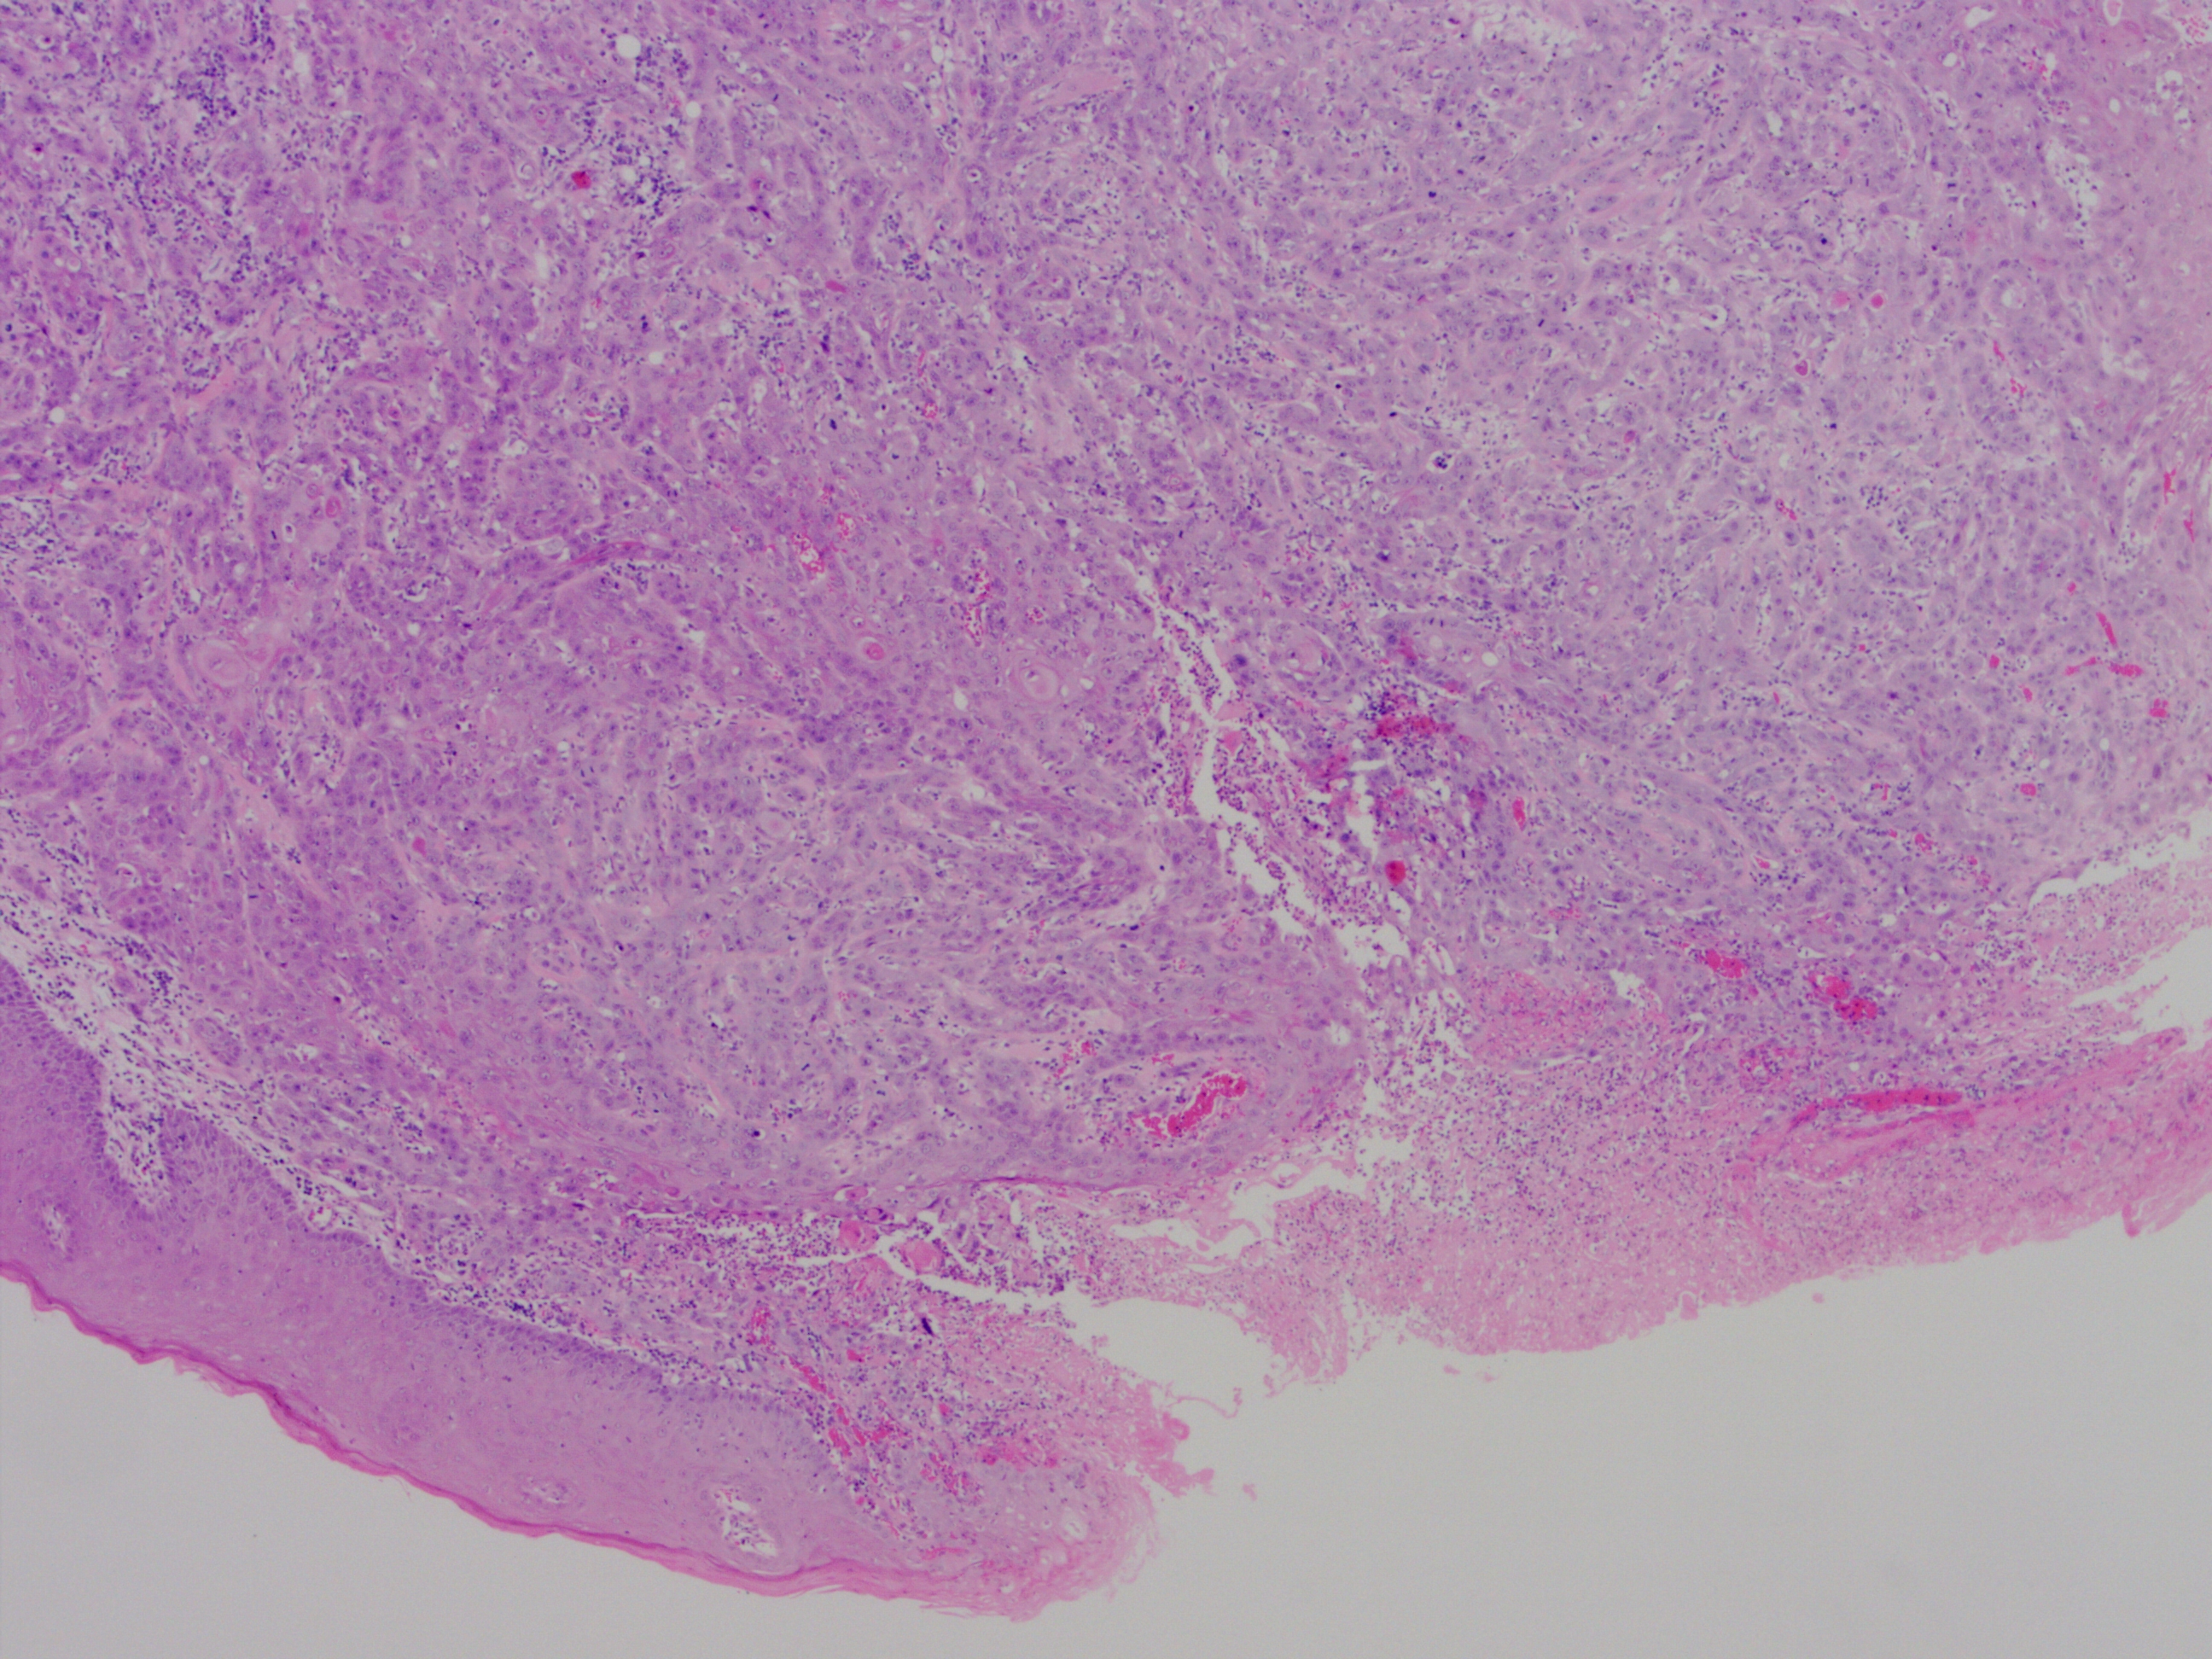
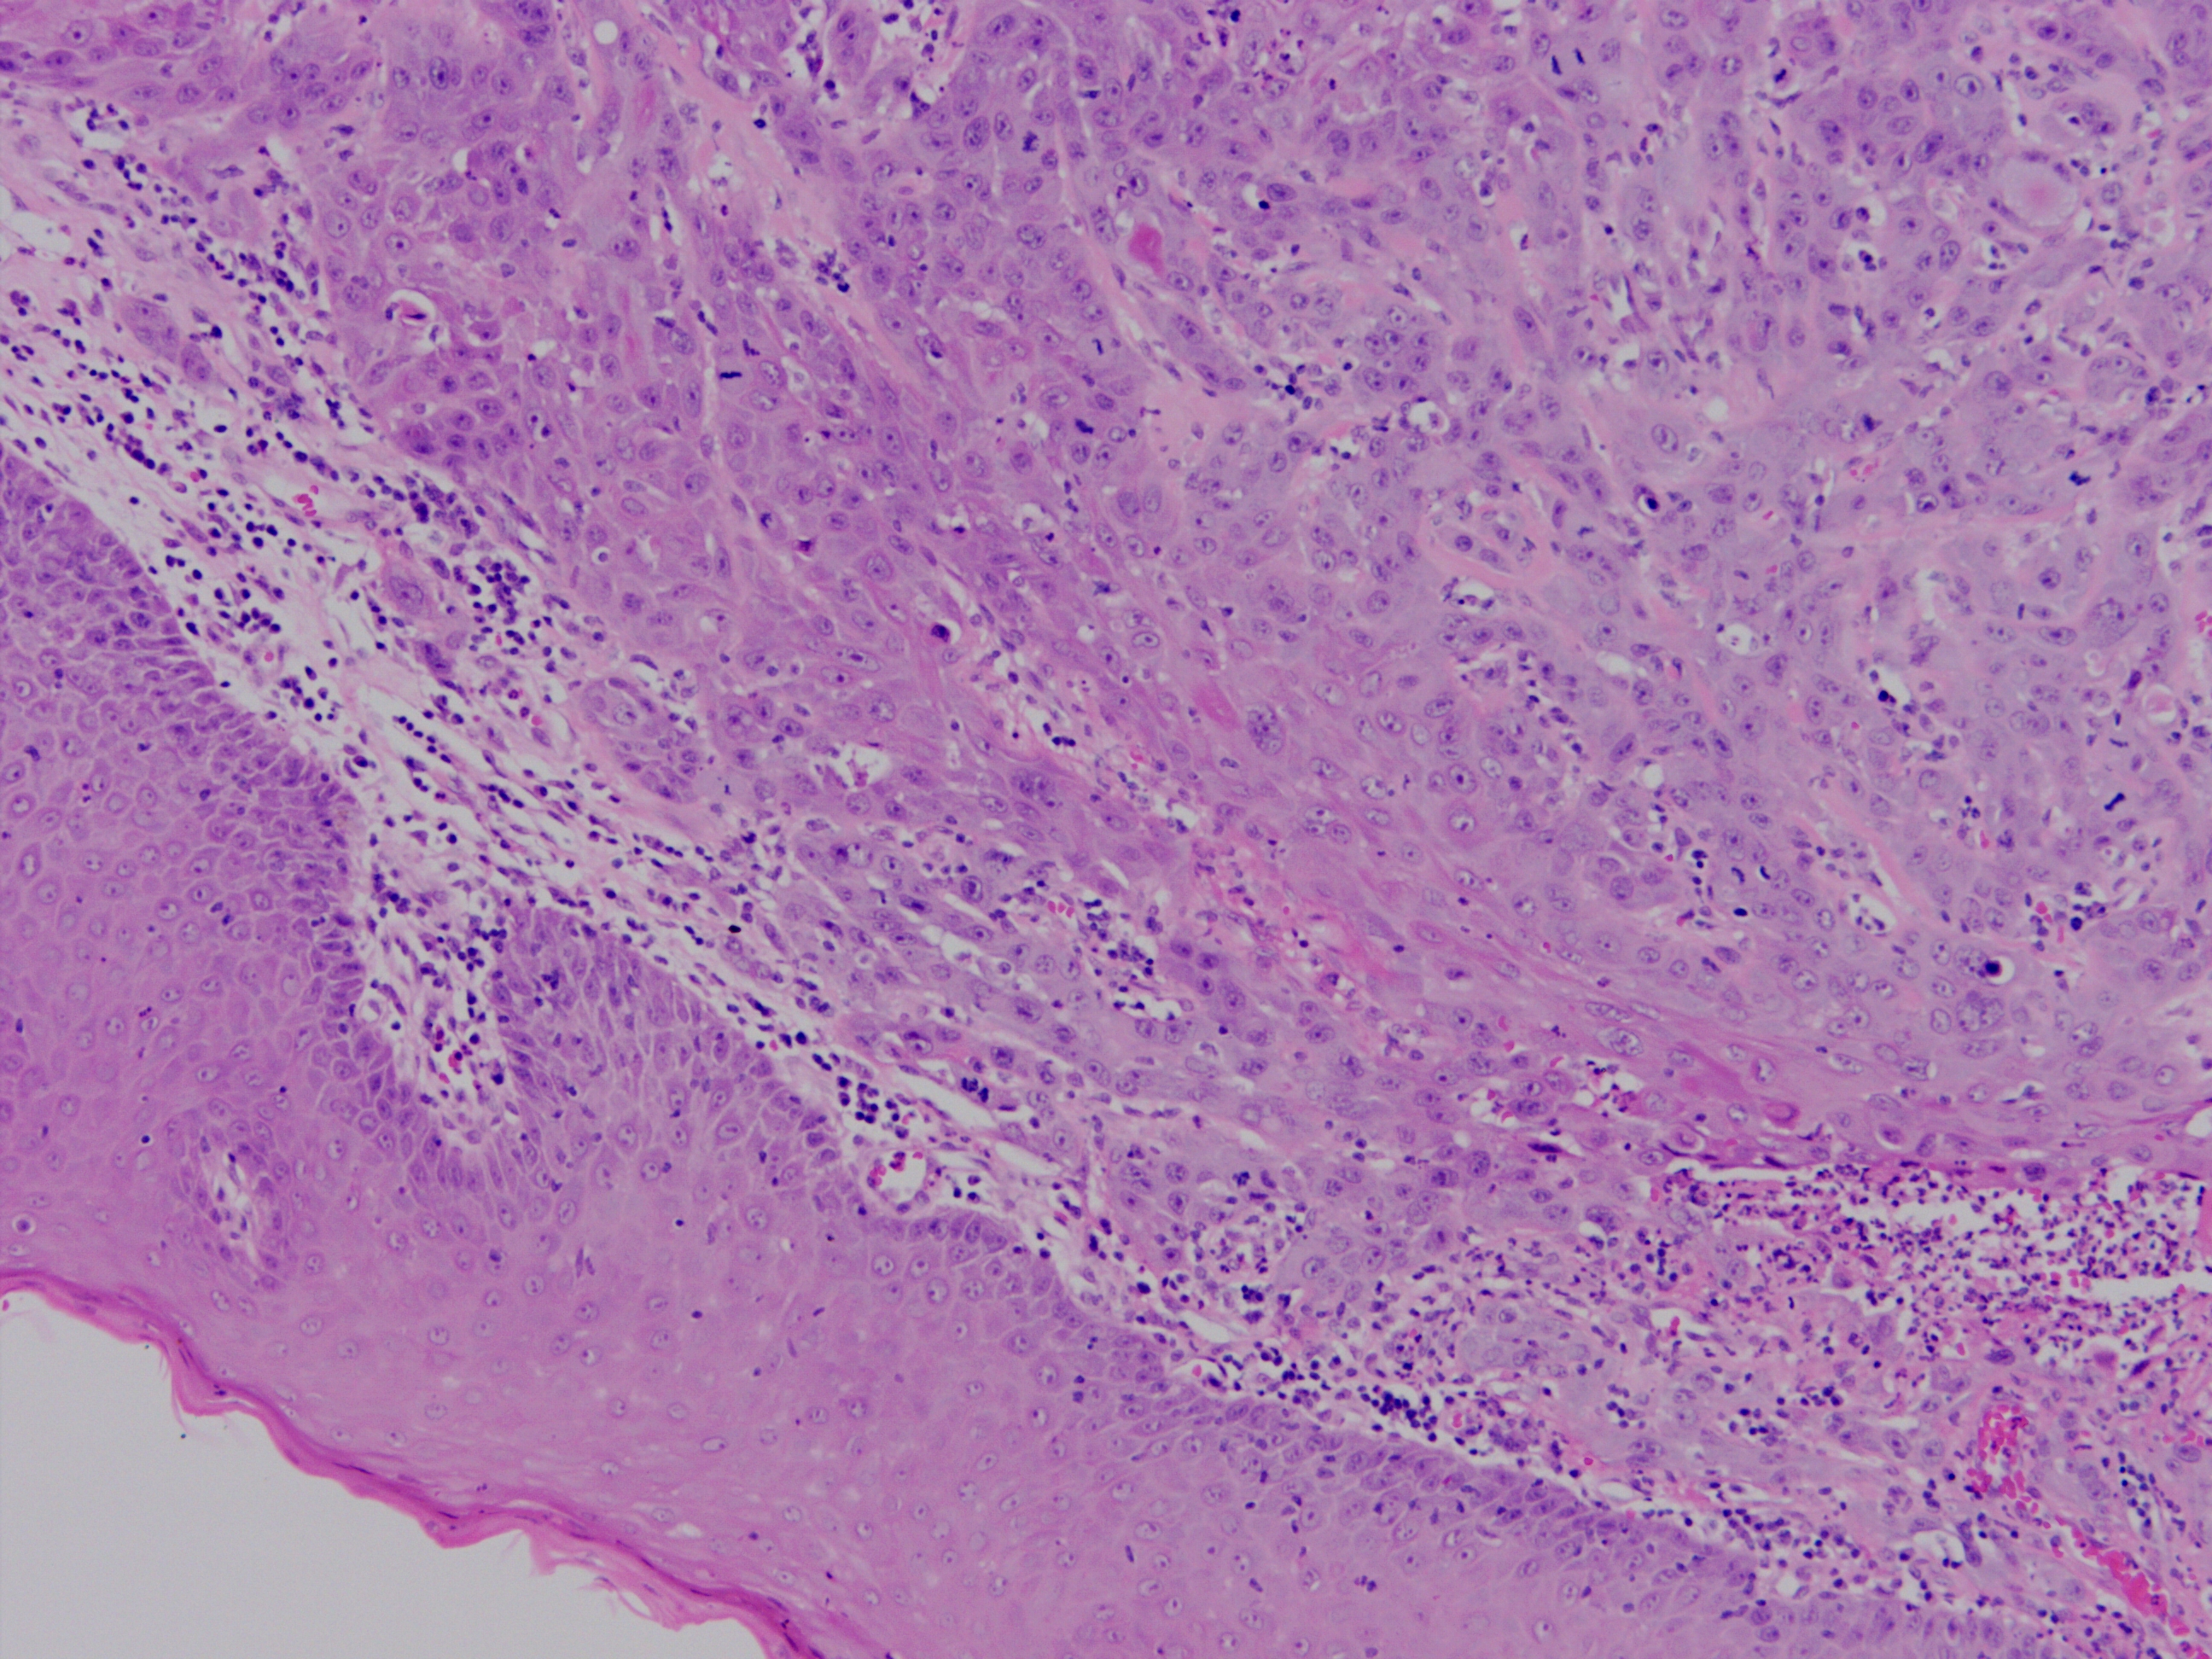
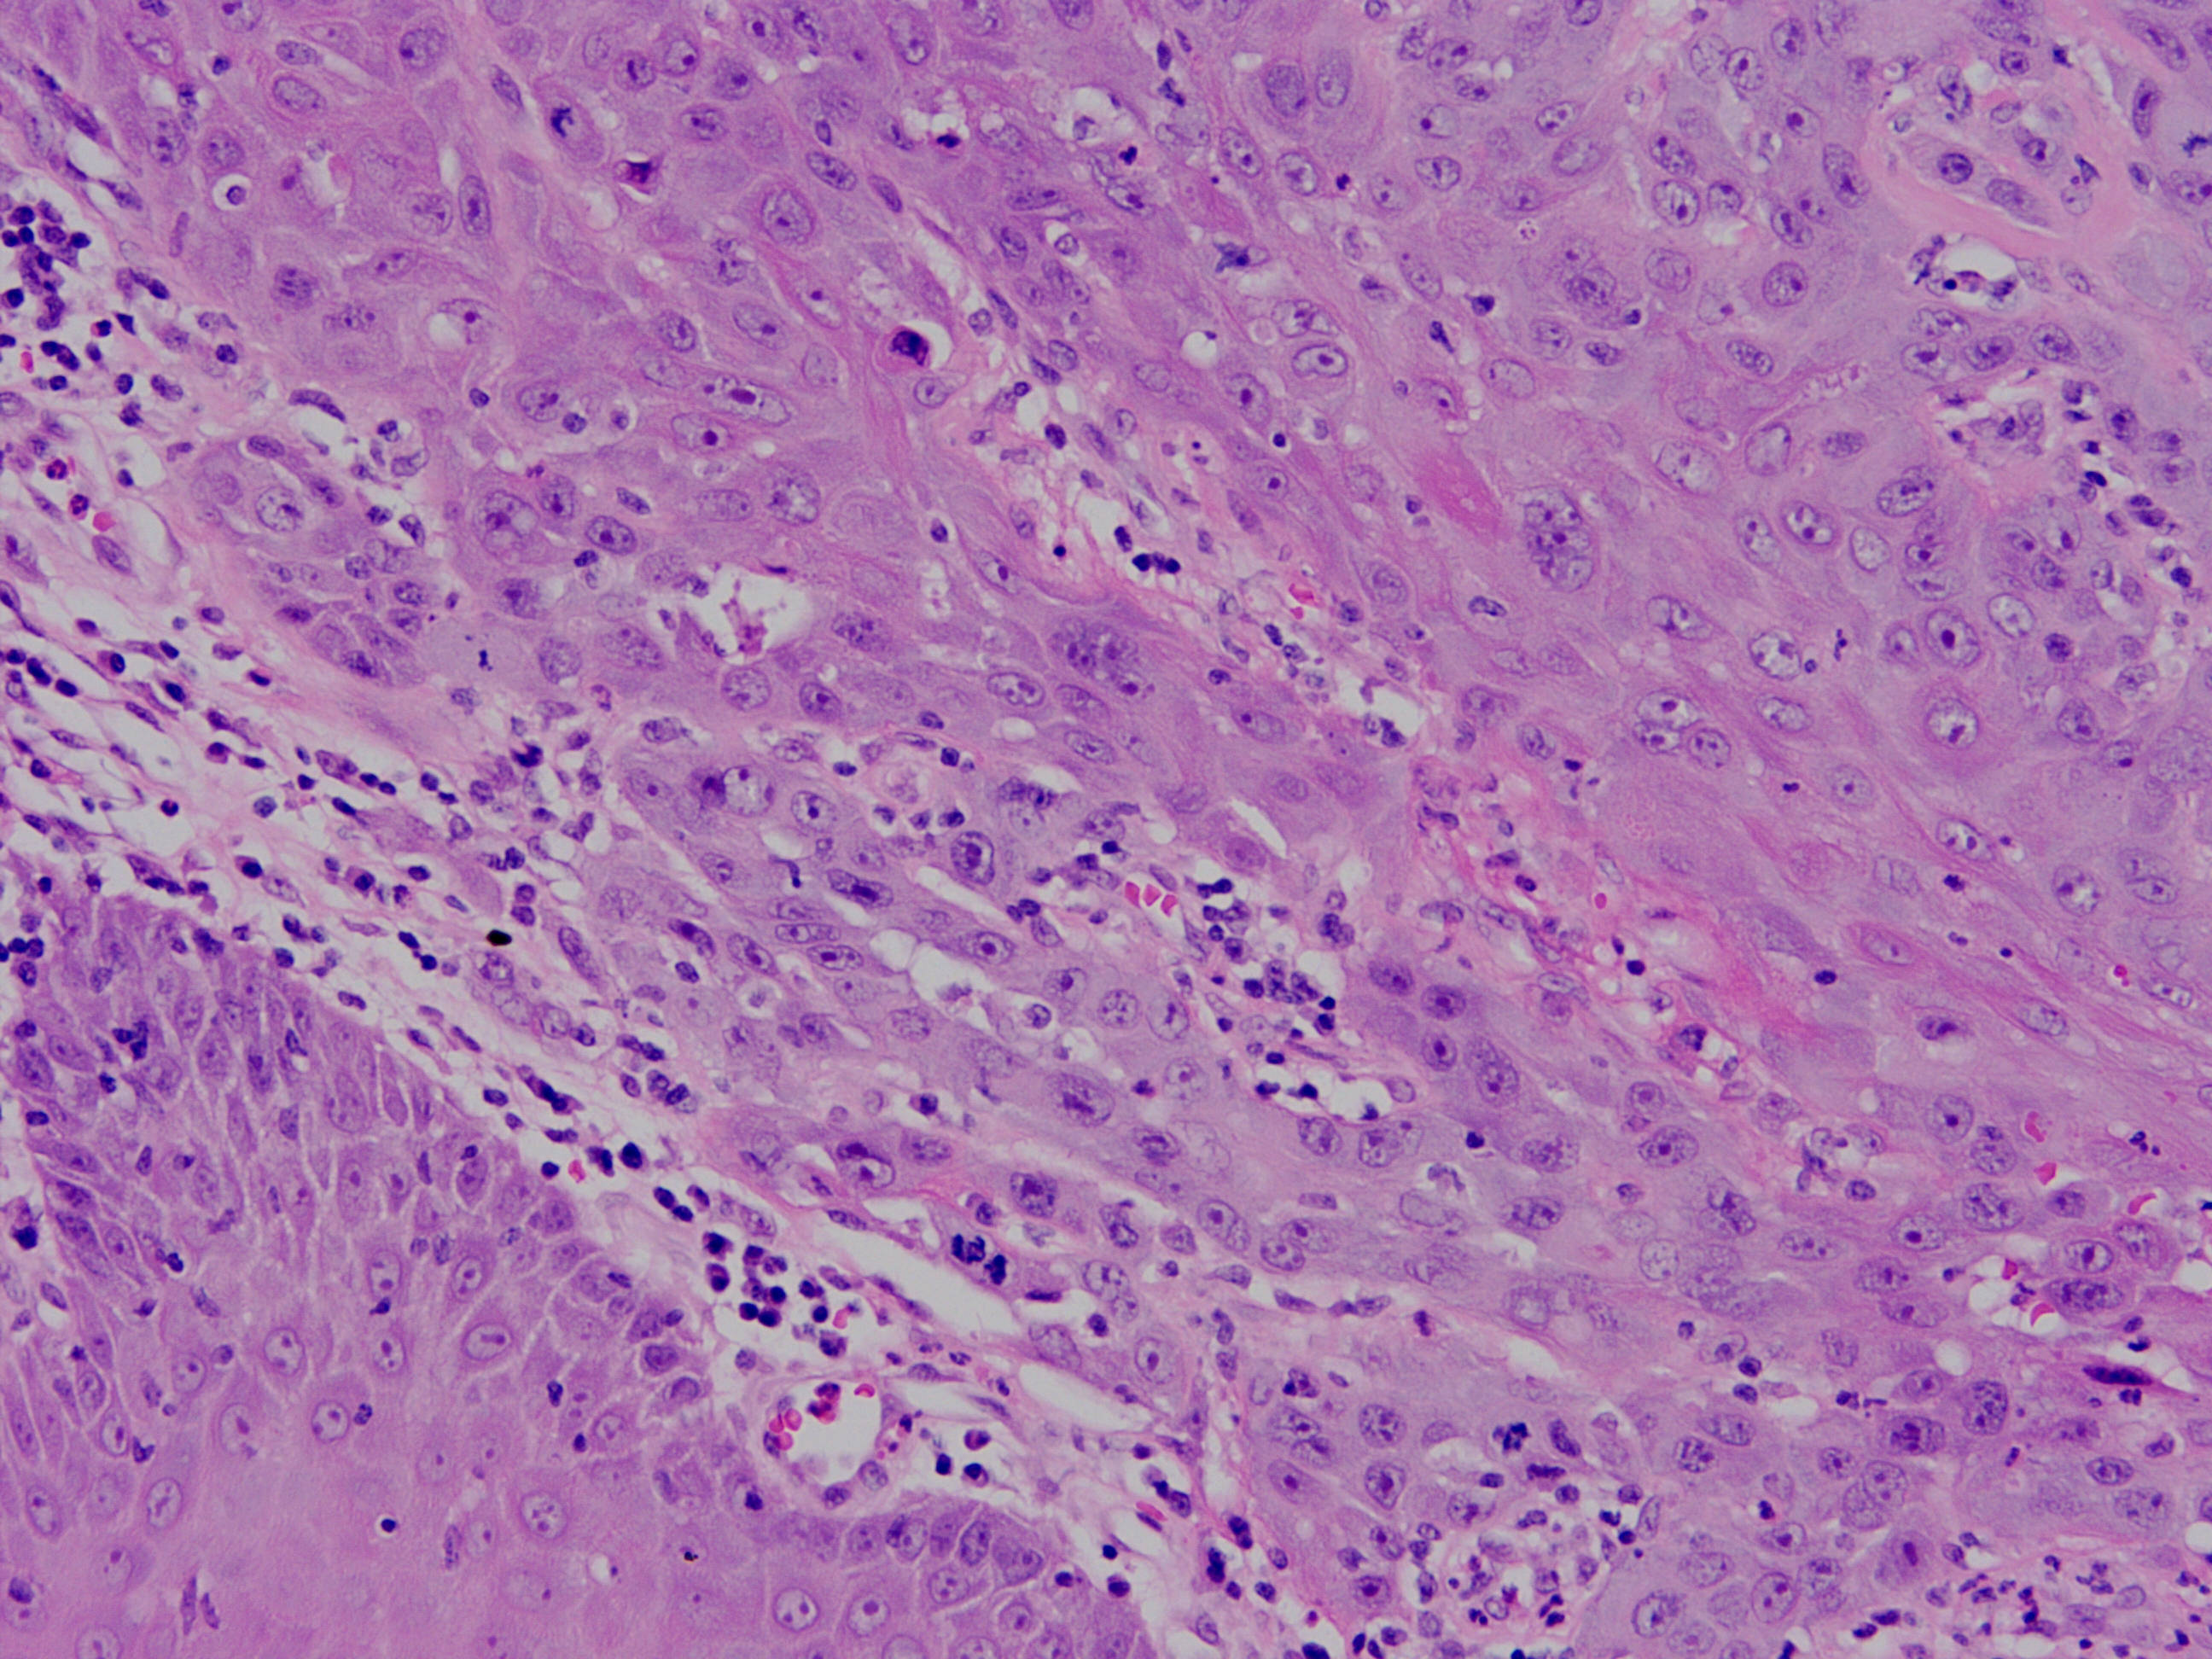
Paraffin section from the tongue, H&E: three microscope photos from the lesion at ×40, ×100 and ×200, in that order.
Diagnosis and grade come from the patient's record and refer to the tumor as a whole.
Diagnosis: oral squamous cell carcinoma
Differentiation: moderately differentiated